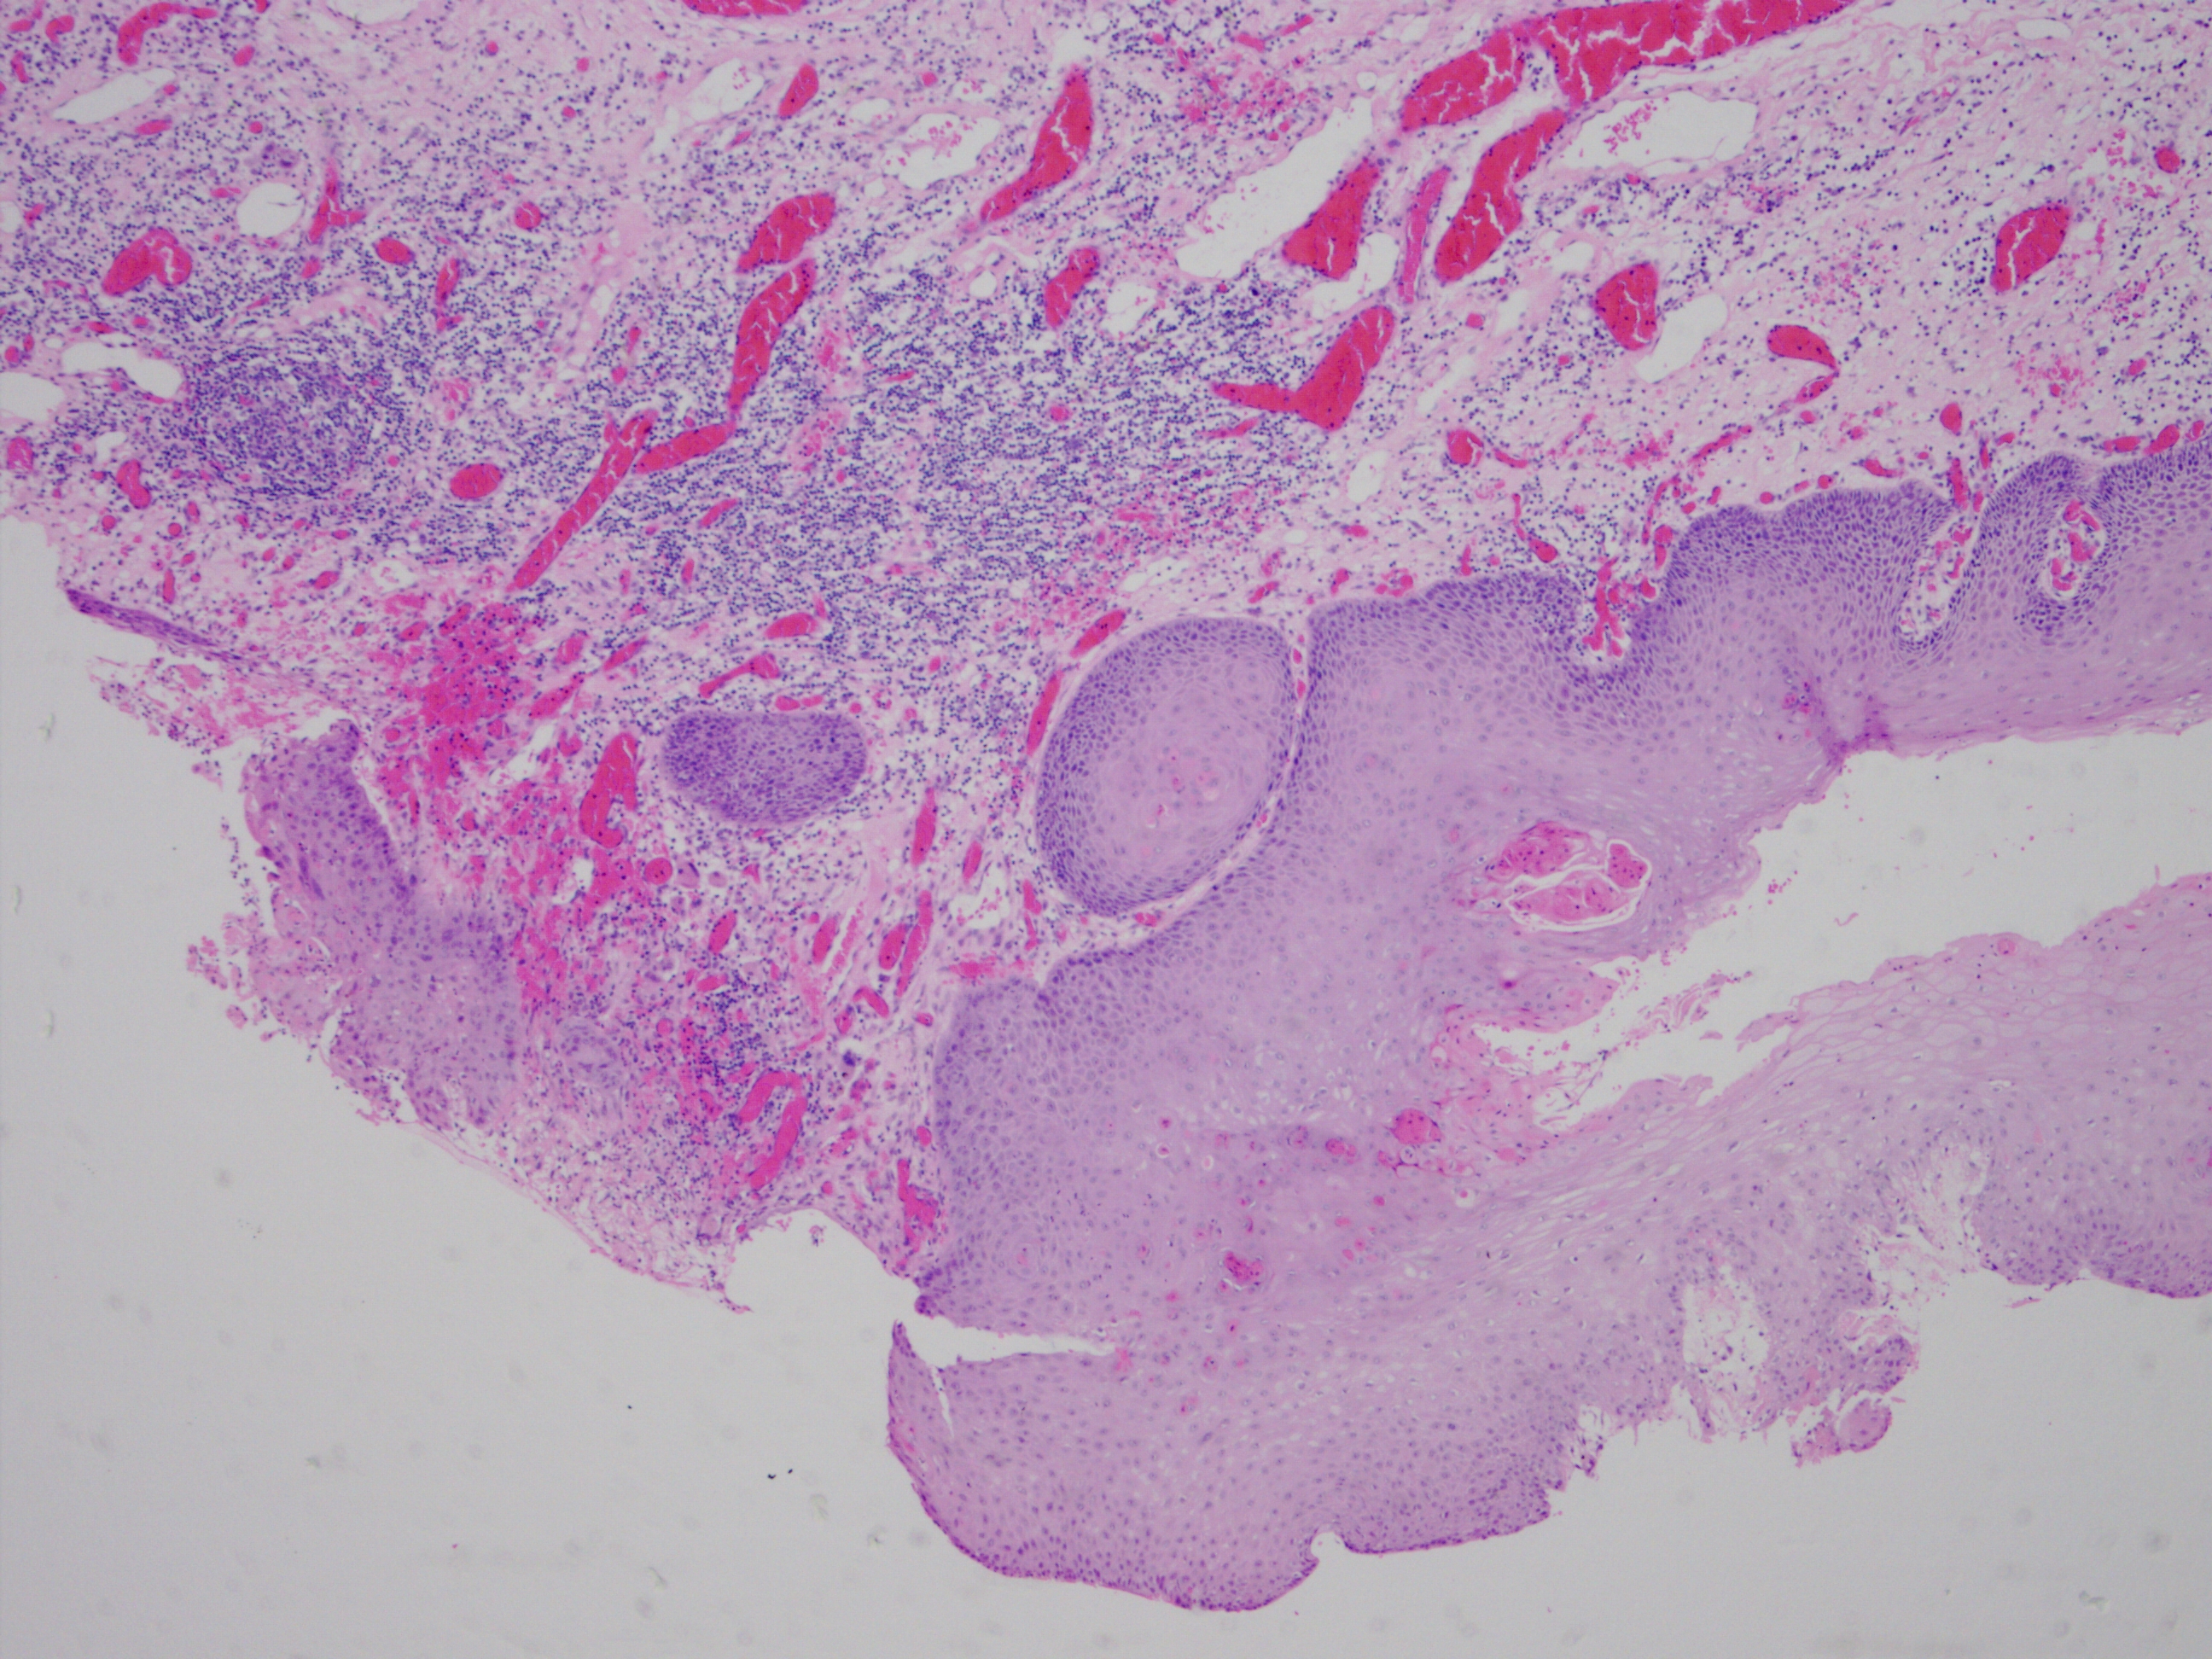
View 1: ×40.
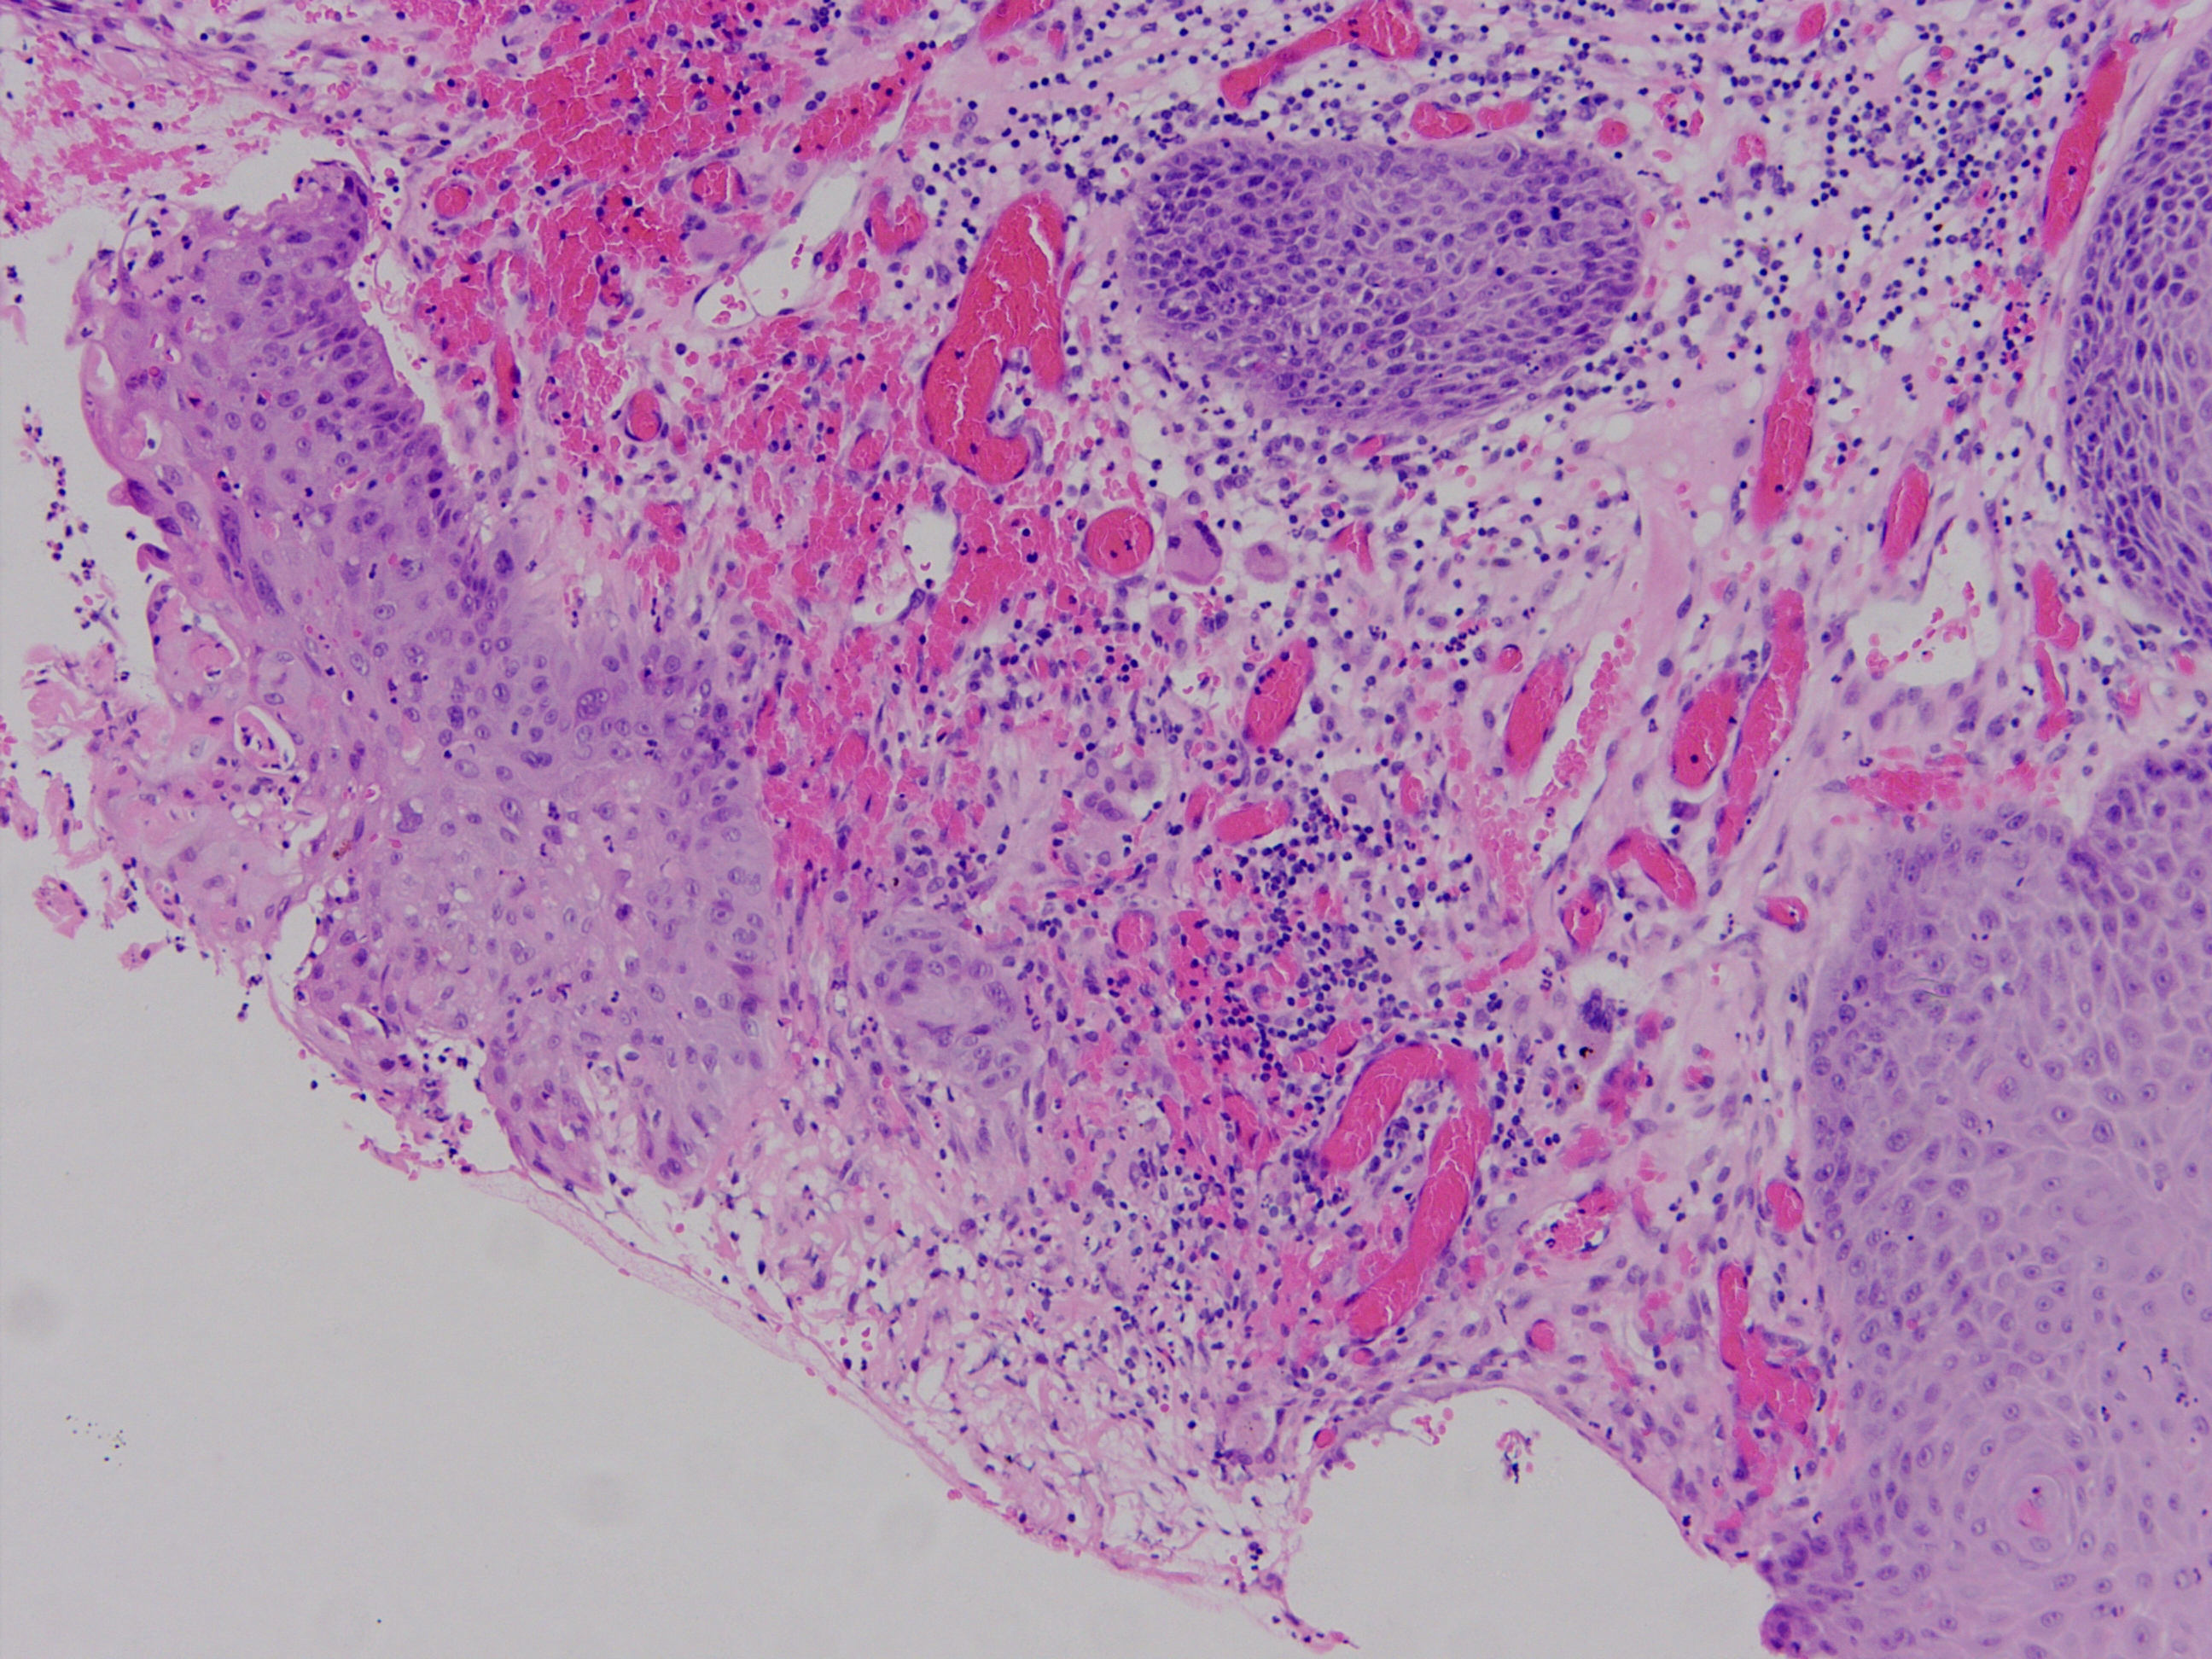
View 2: ×100.
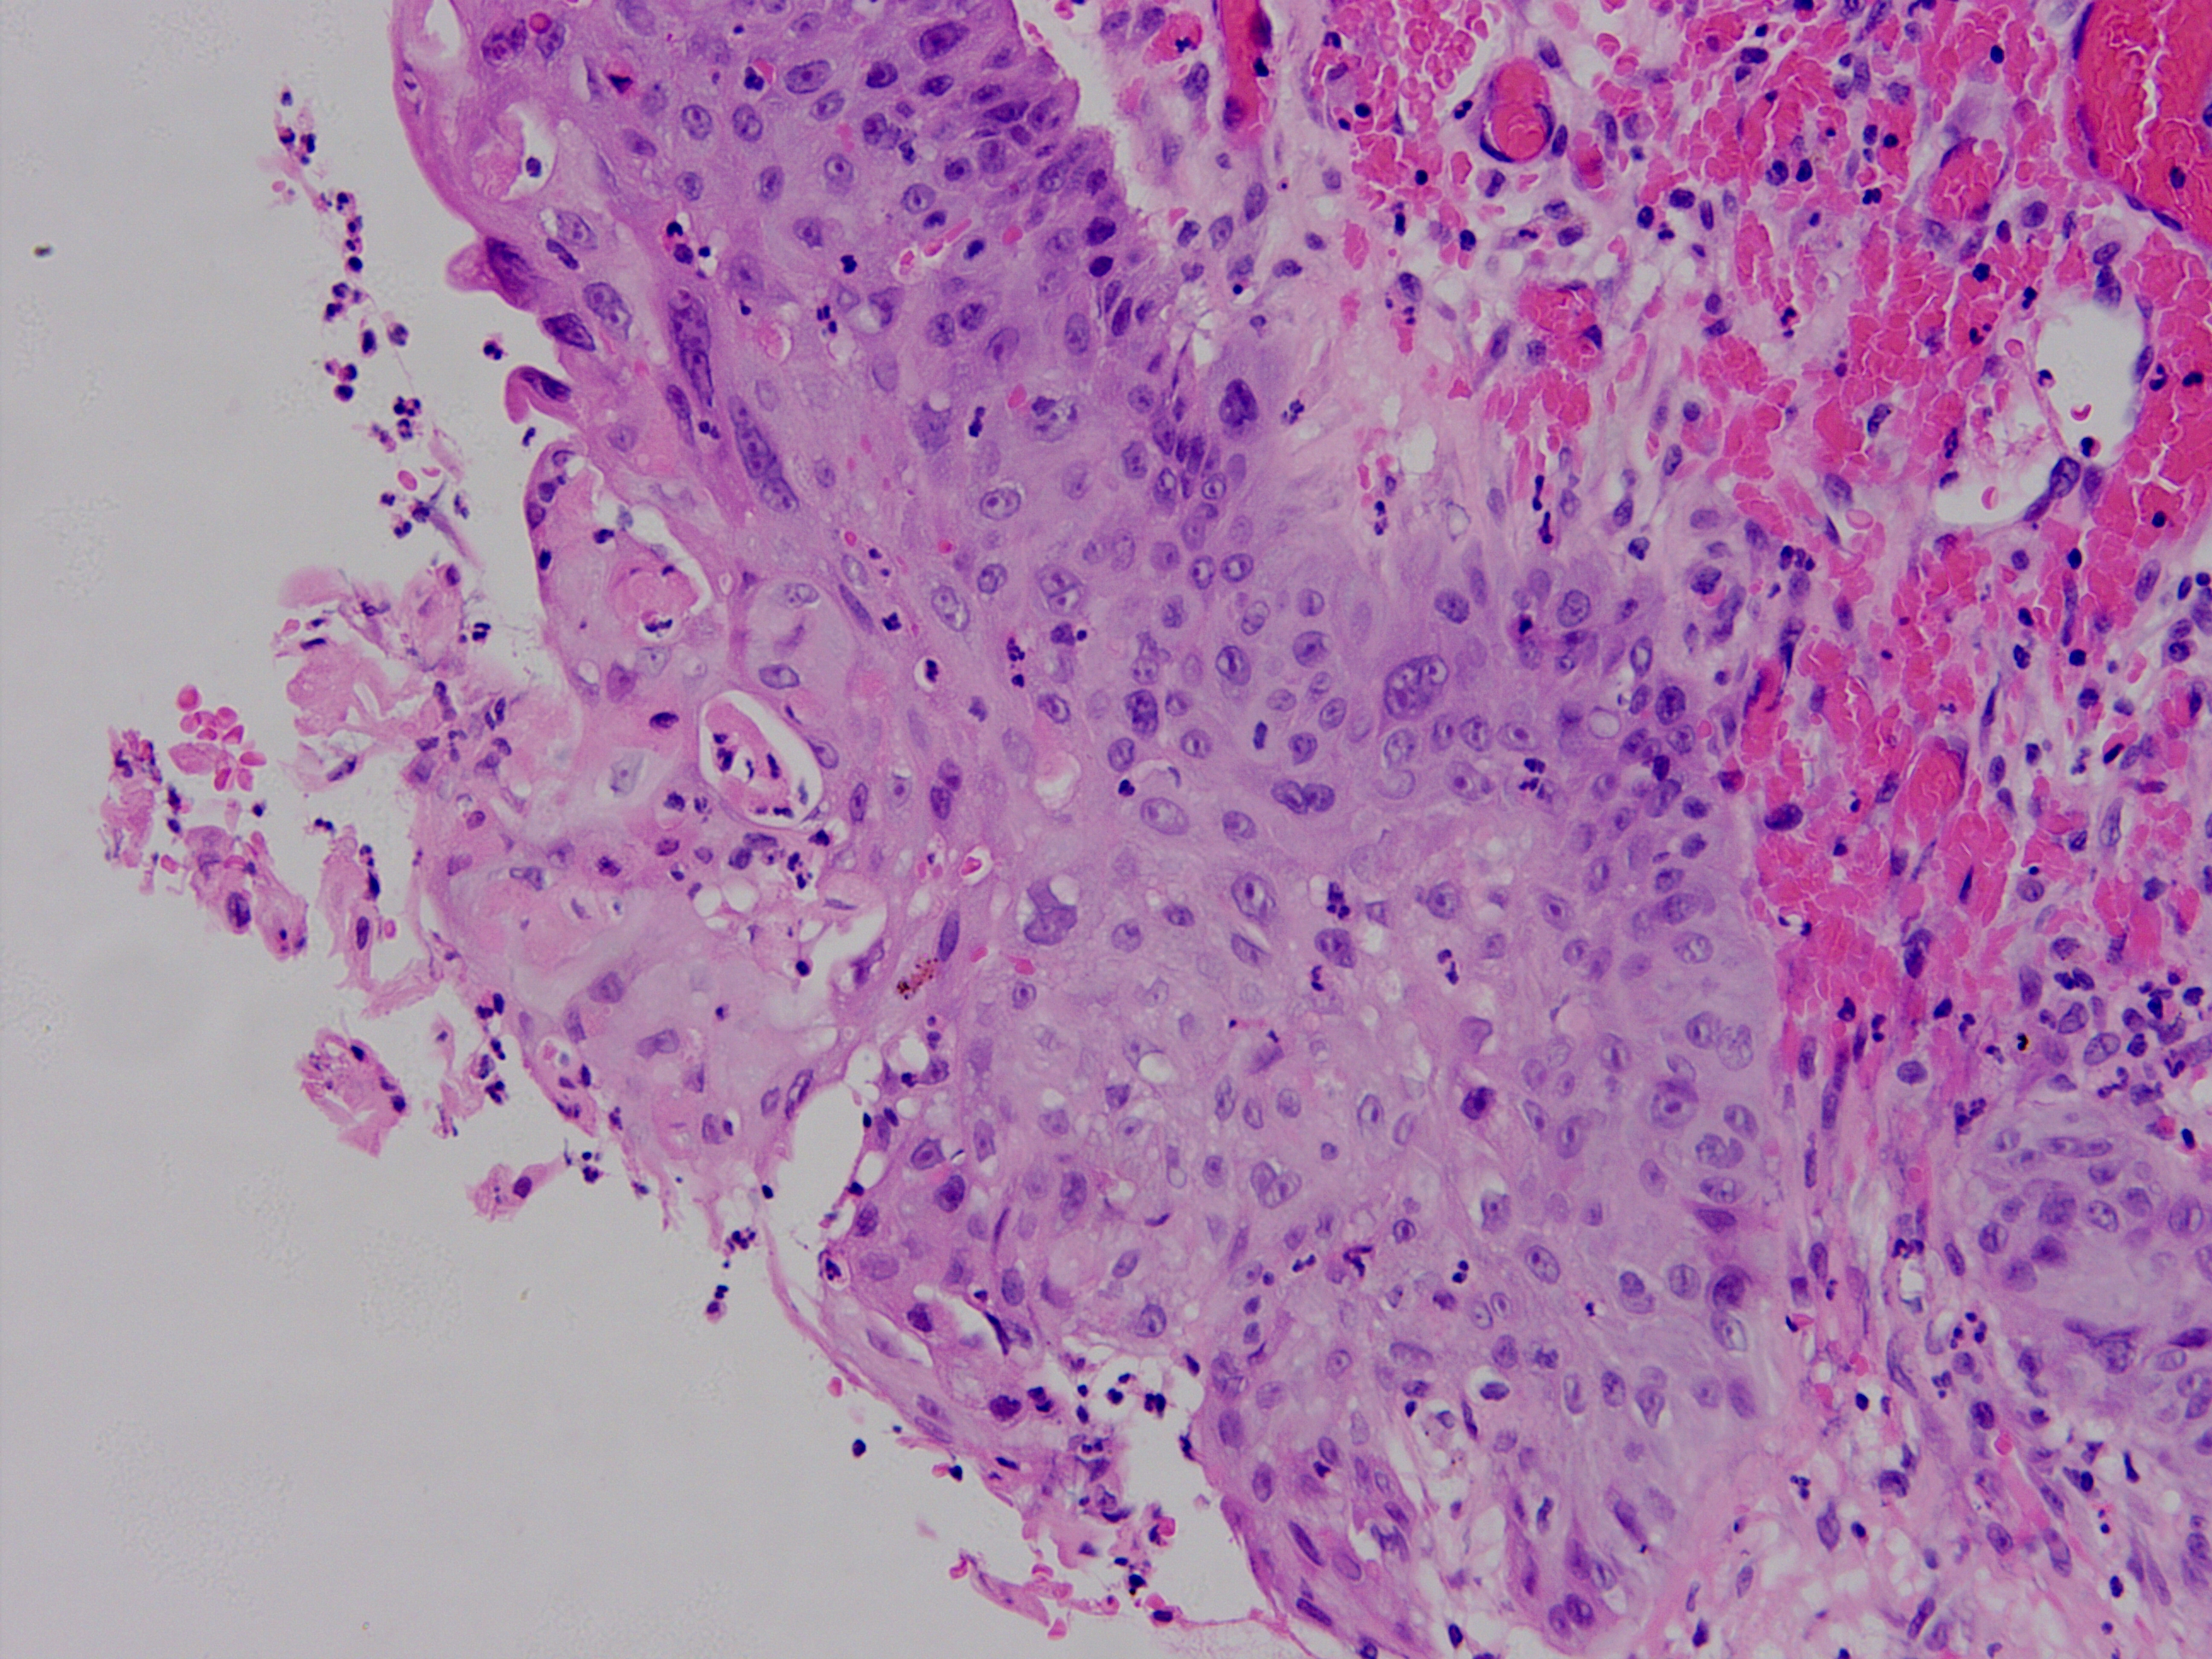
View 3: ×200.
Histology of a lesion of the oral cavity or oropharynx (H&E). The pathologist photographed the tumor.
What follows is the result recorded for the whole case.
Diagnosis: squamous cell carcinoma
Histologic grade: moderately differentiated